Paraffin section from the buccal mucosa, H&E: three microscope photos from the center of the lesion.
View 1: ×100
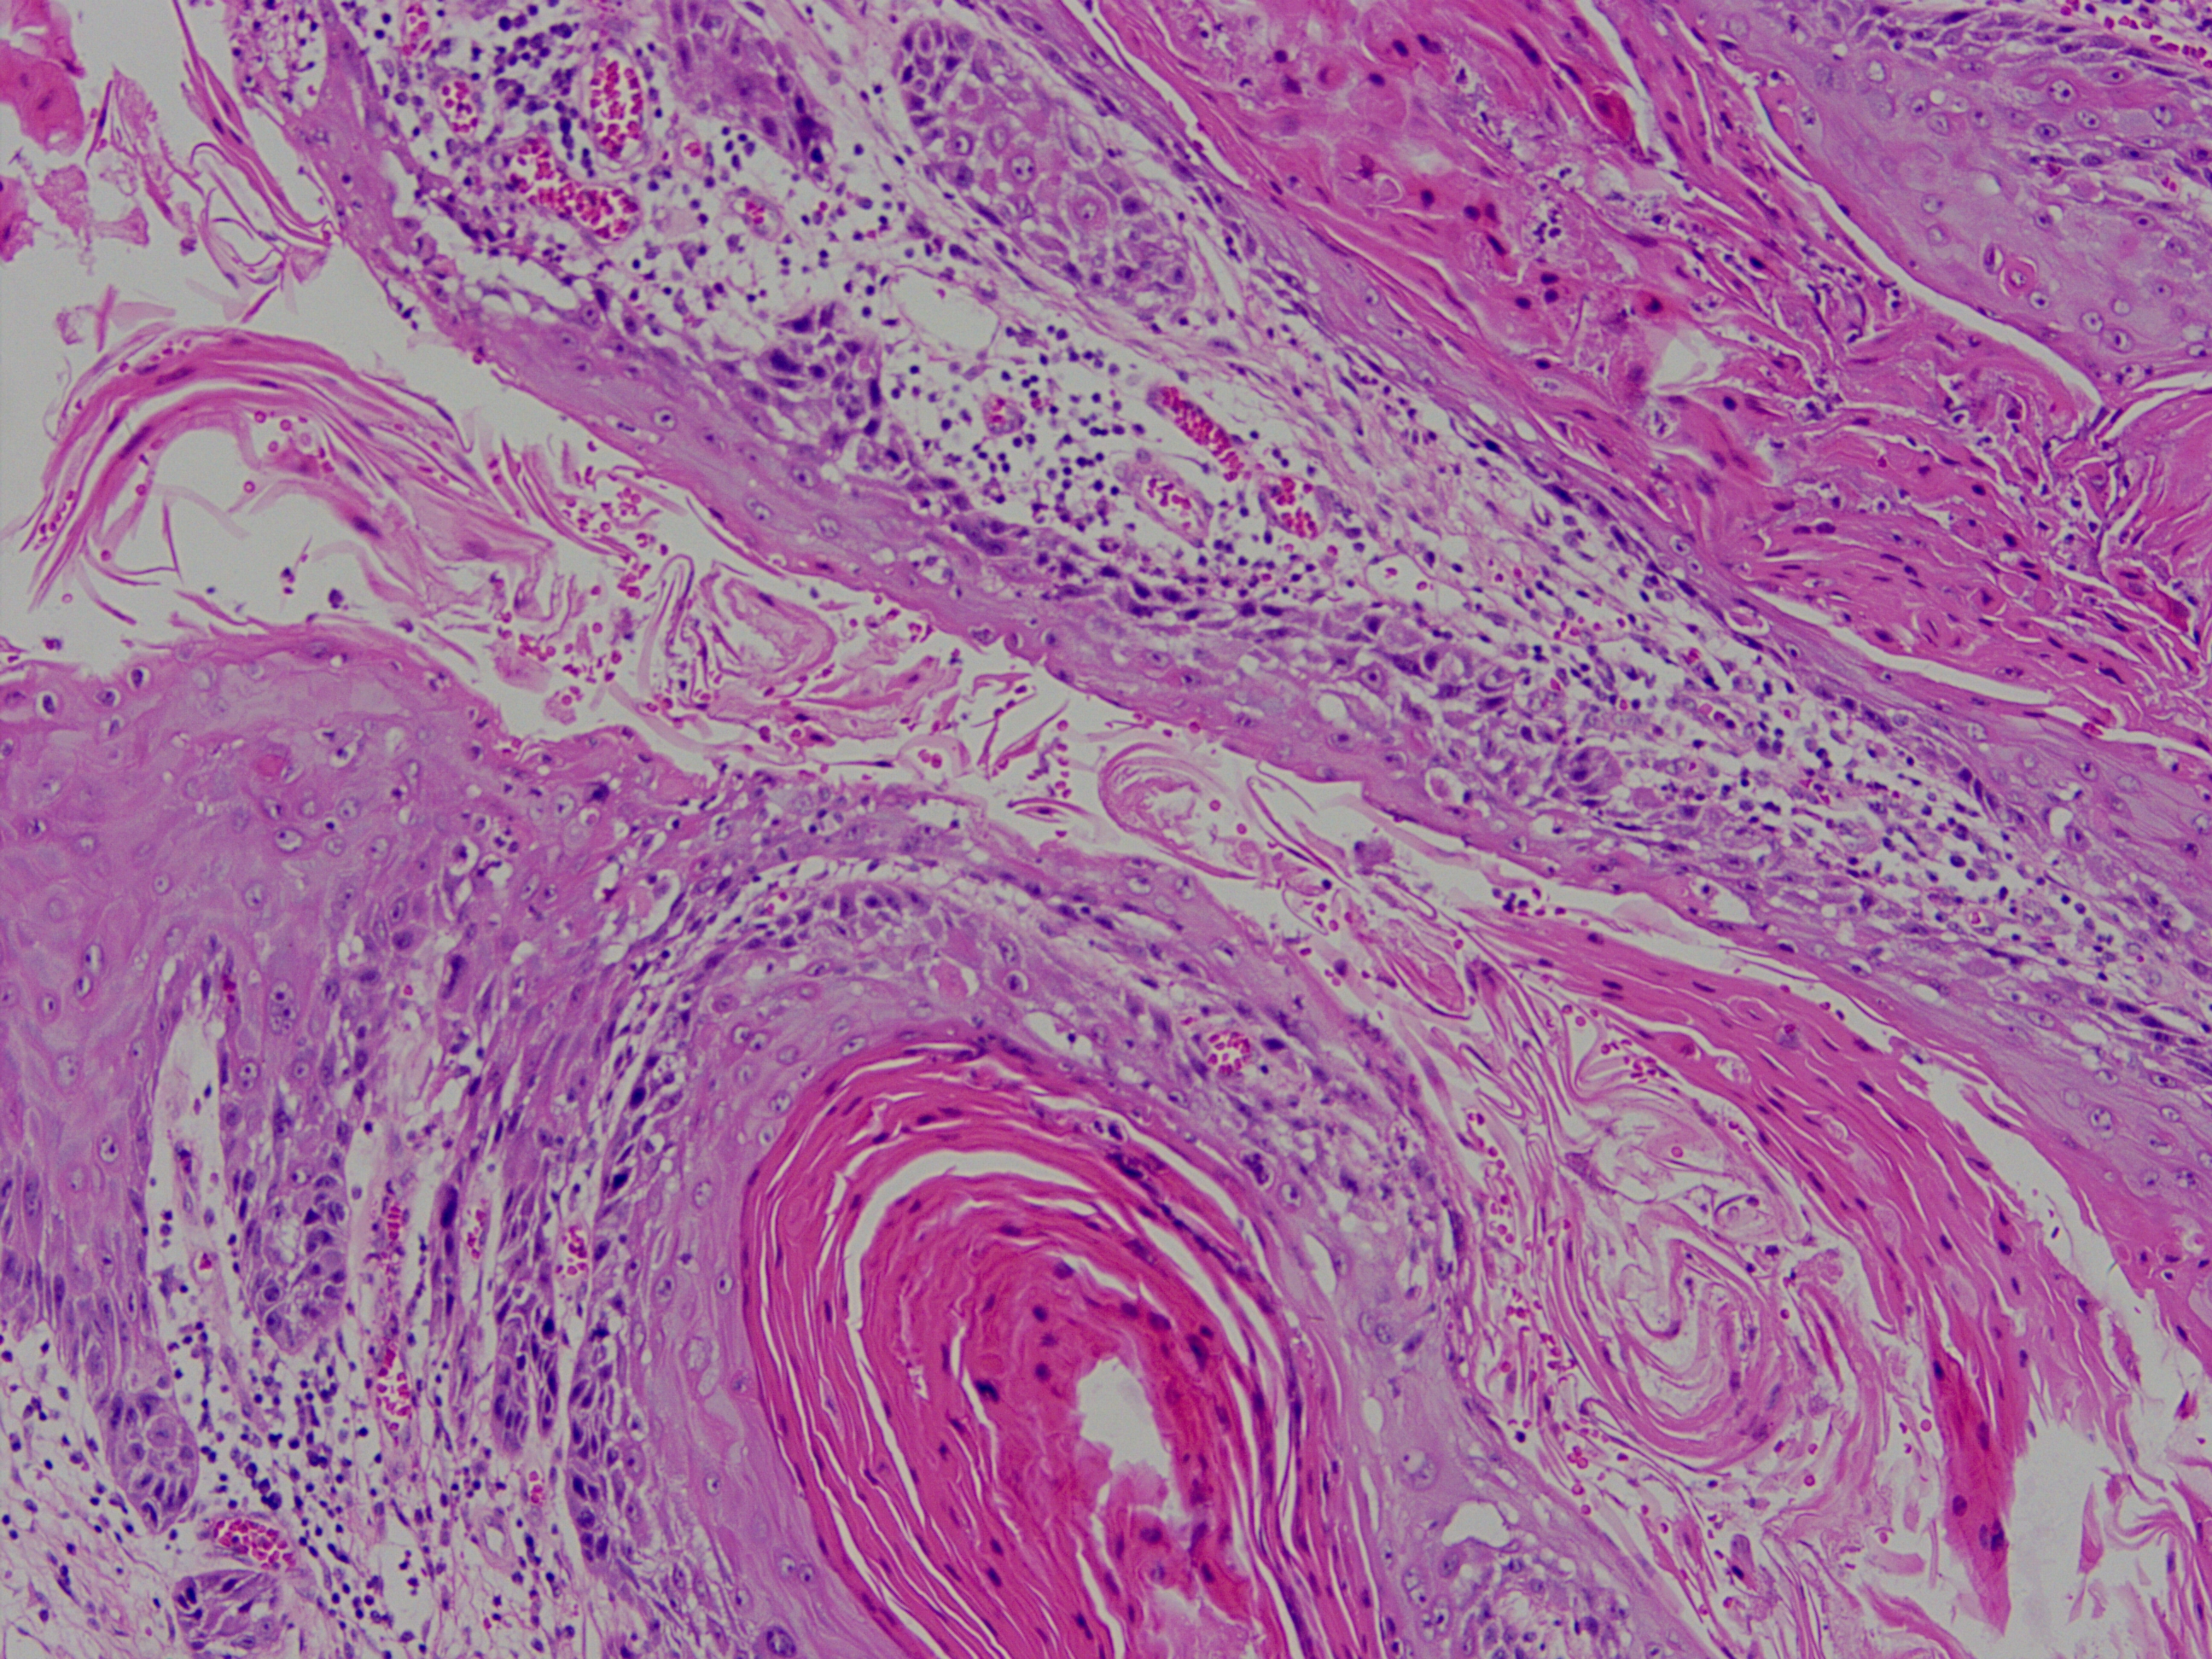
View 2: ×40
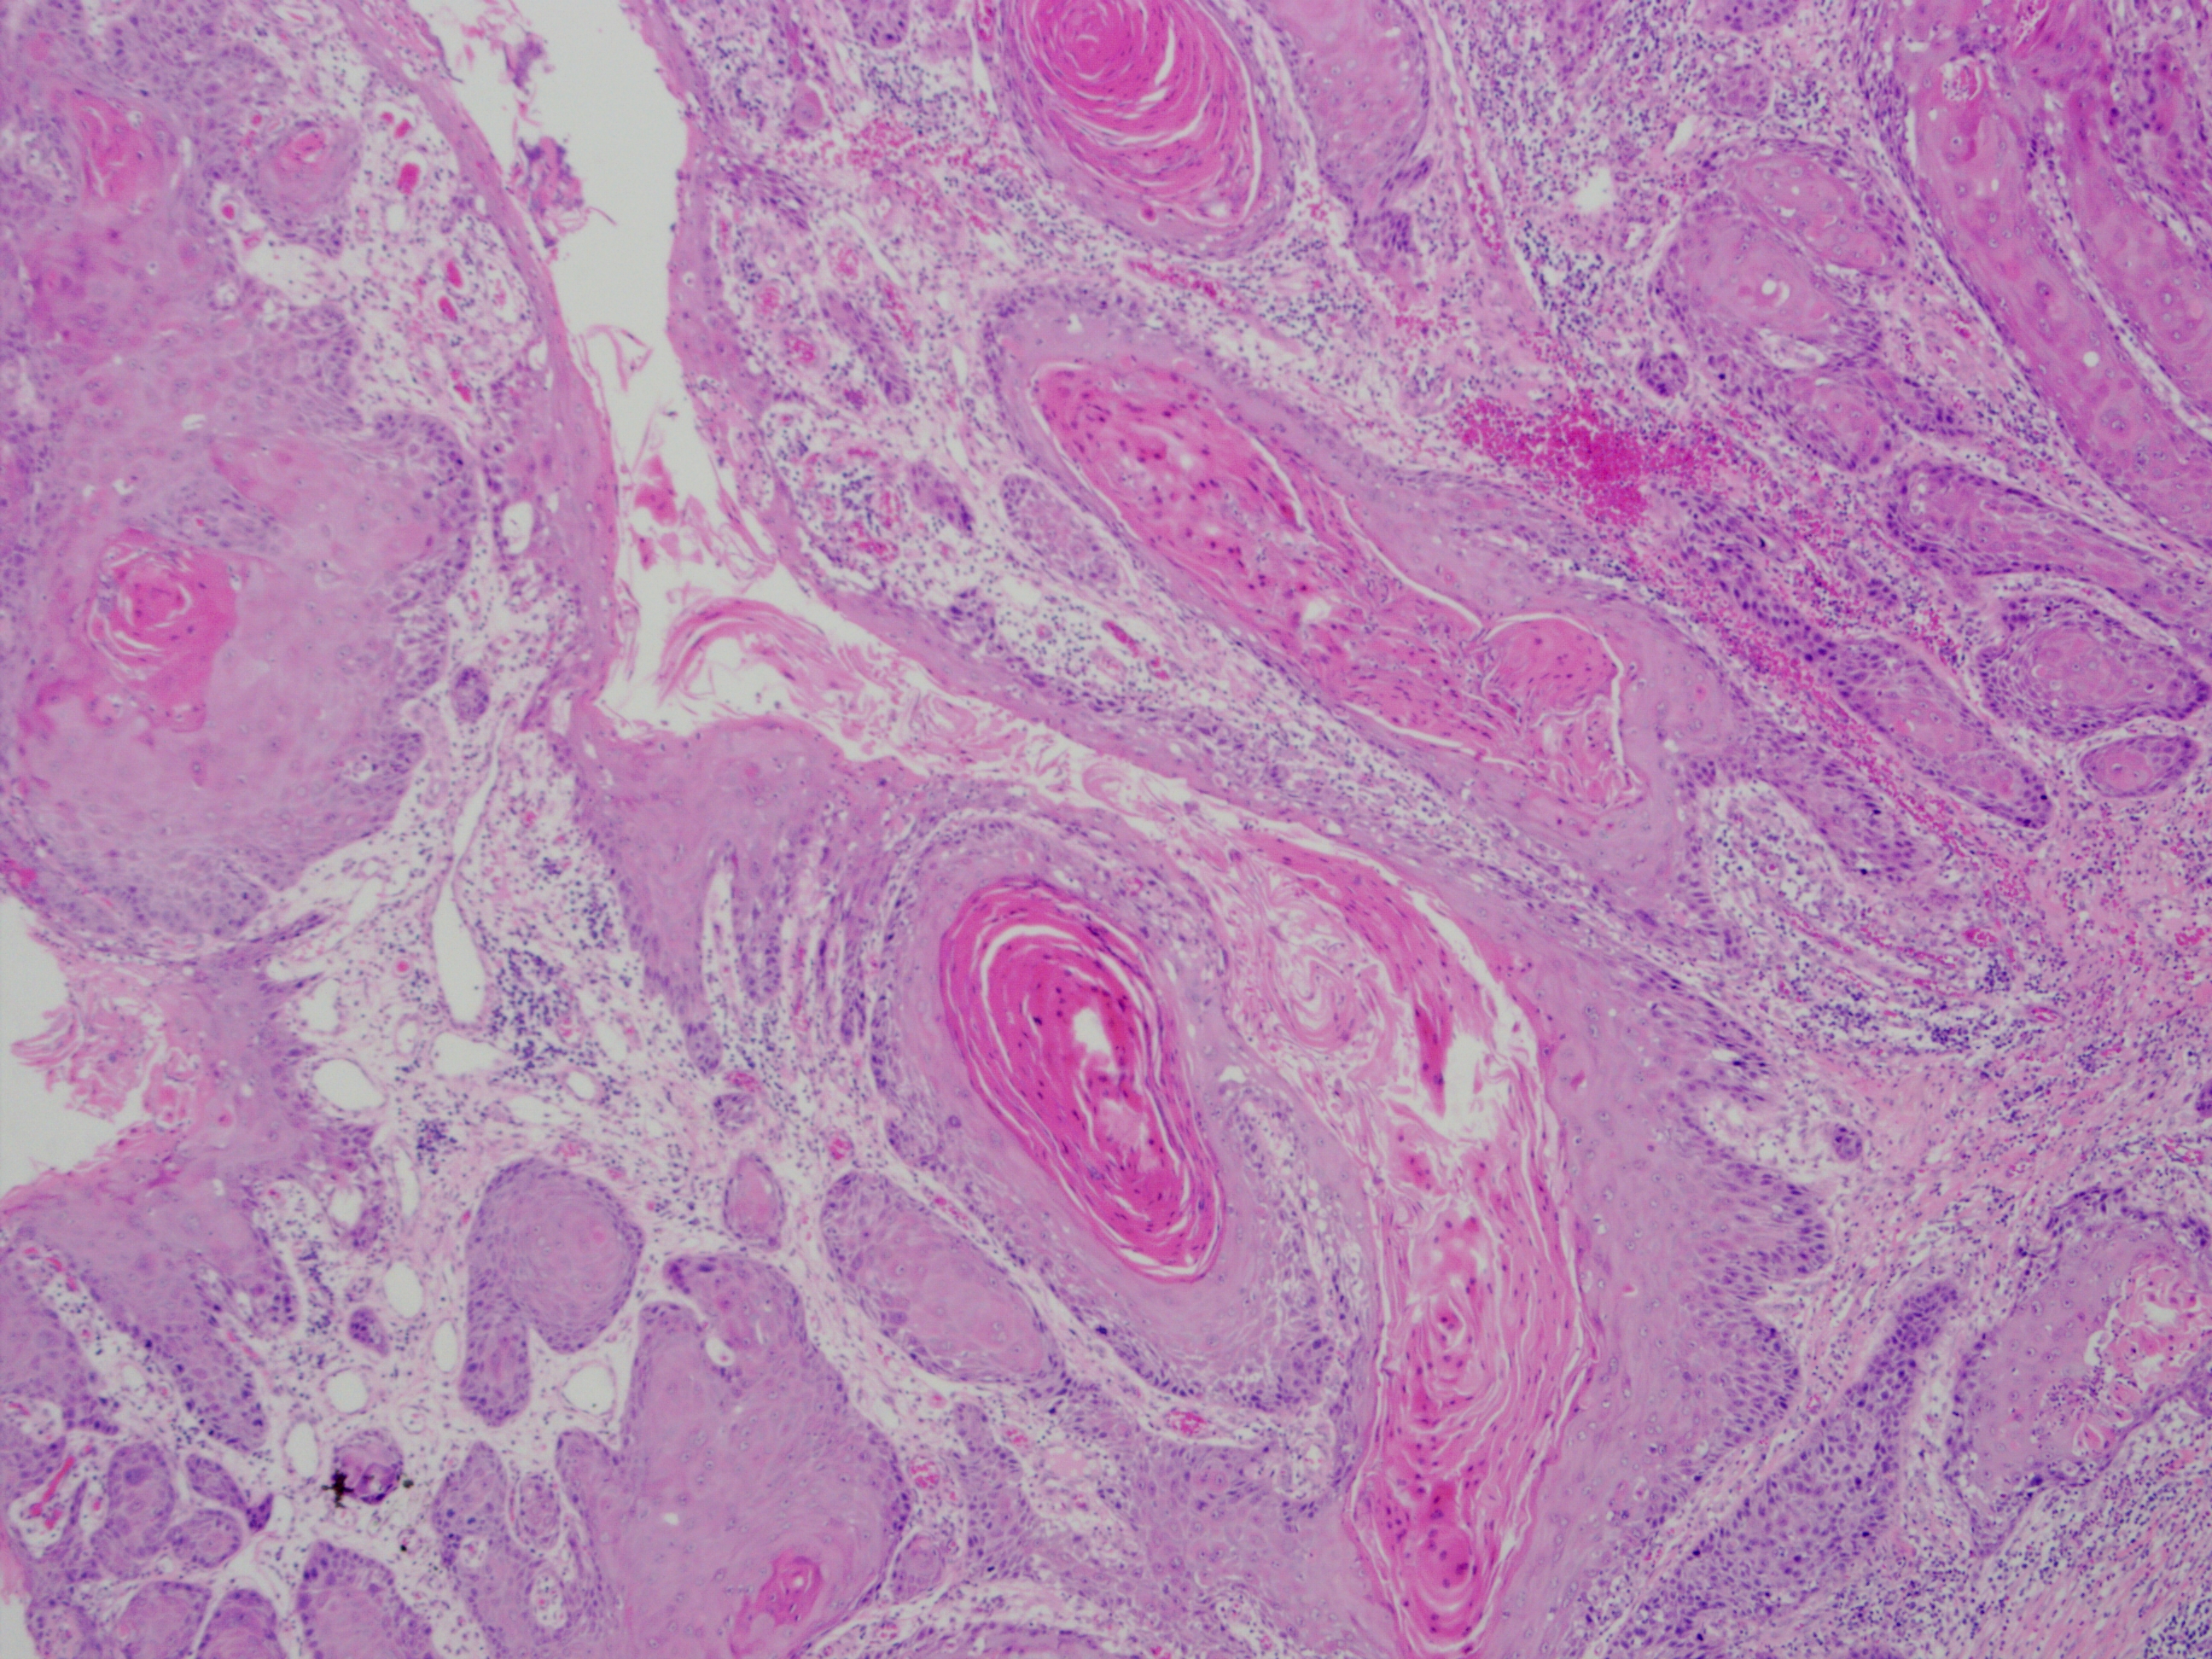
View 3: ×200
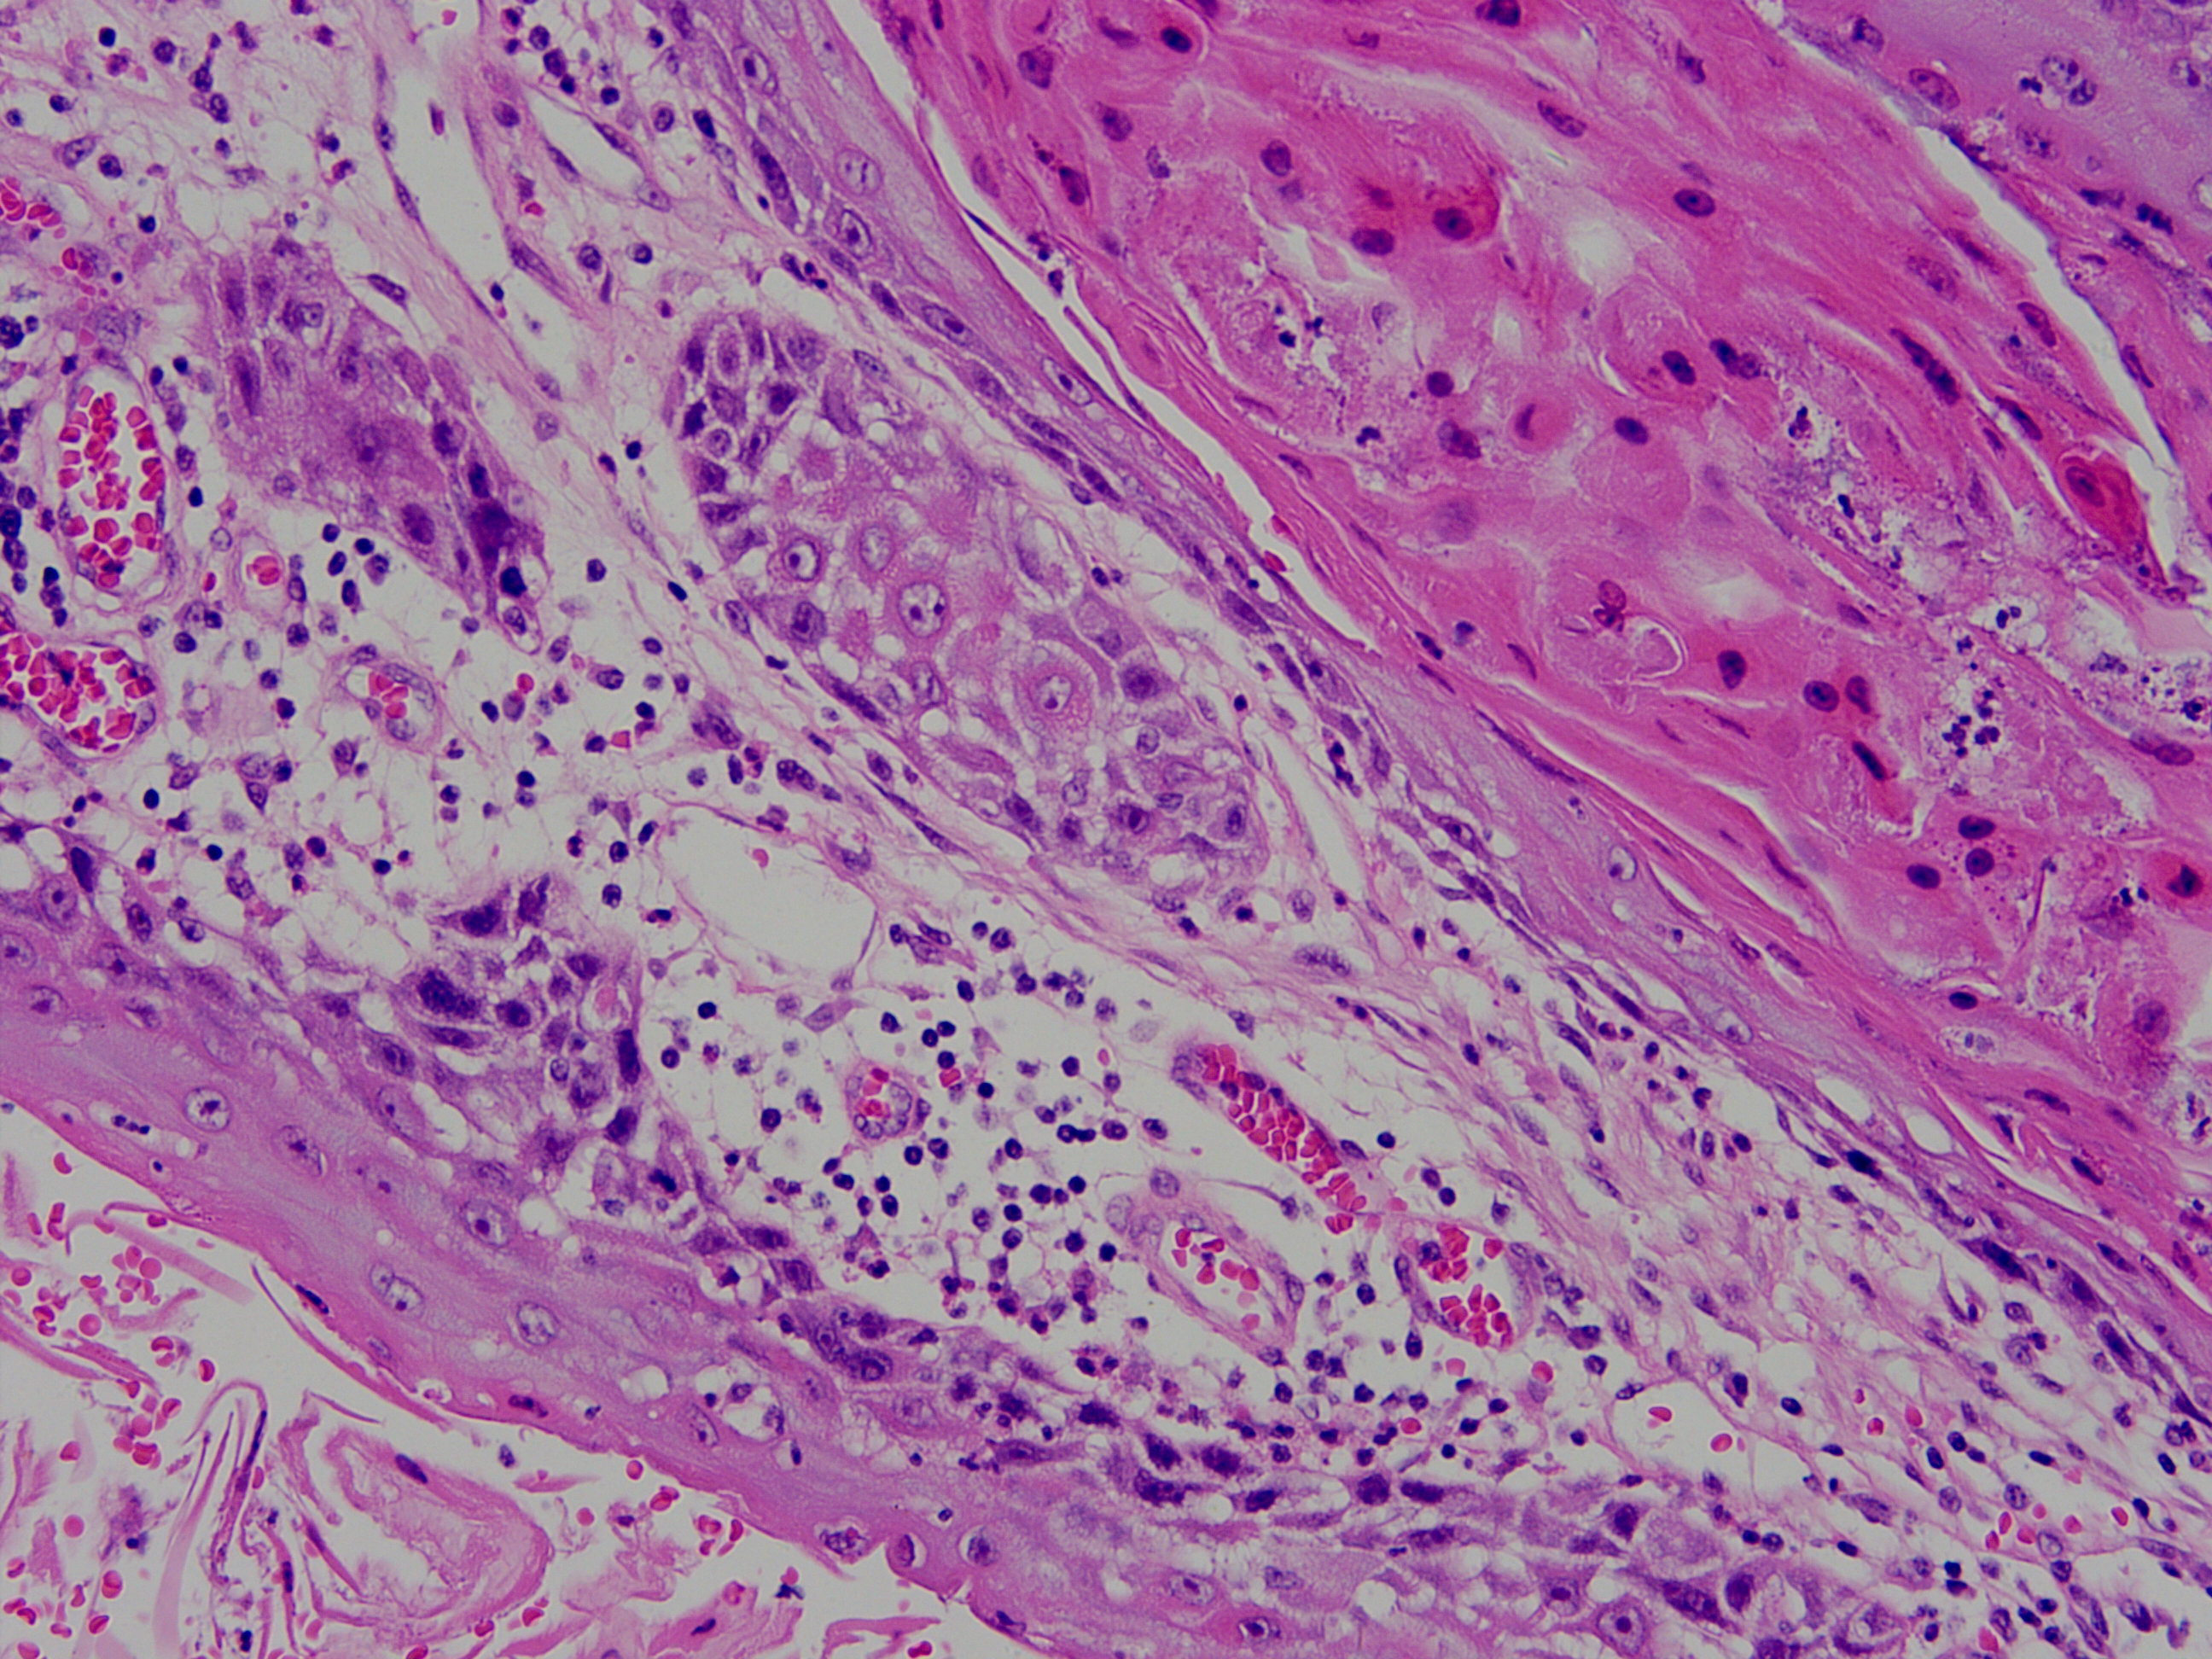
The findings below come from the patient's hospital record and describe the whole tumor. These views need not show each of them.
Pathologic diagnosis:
Moderately differentiated oral squamous cell carcinoma.
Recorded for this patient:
No evidence of perineural invasion (PNI), vascular invasion or lymph node metastasis is recorded. The surgical margin was negative.